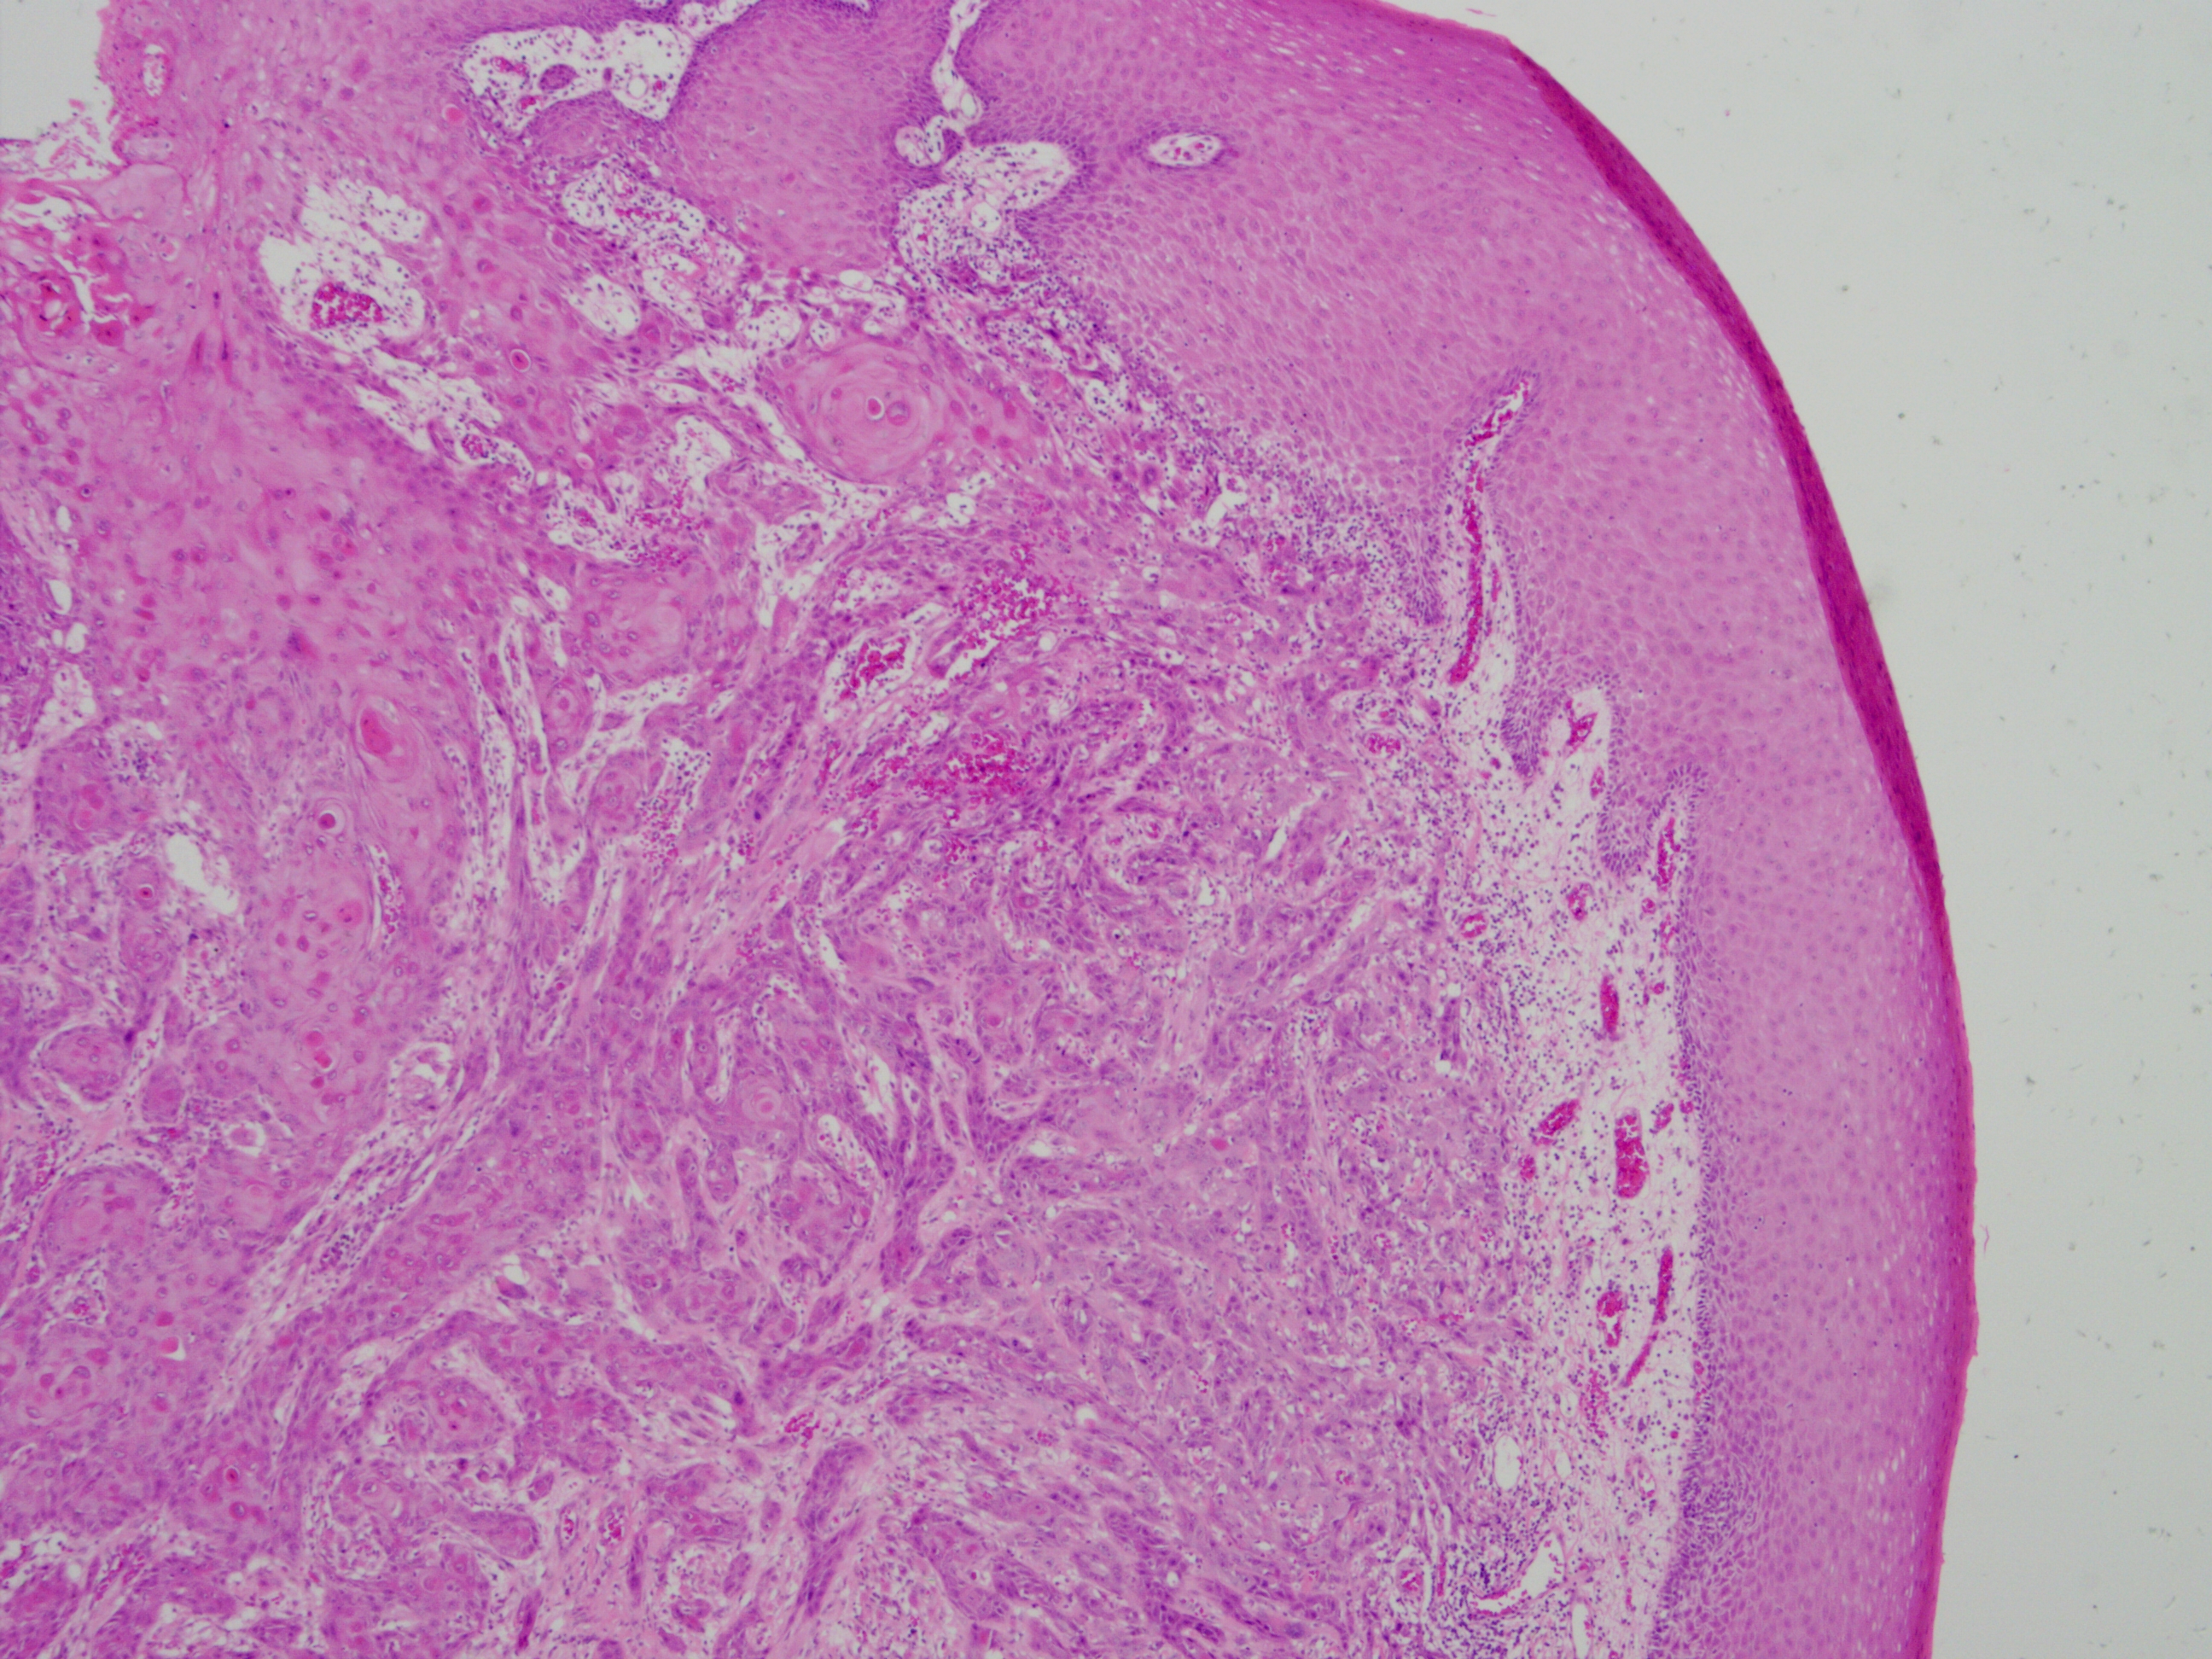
Figure 1. H&E, original magnification ×40.
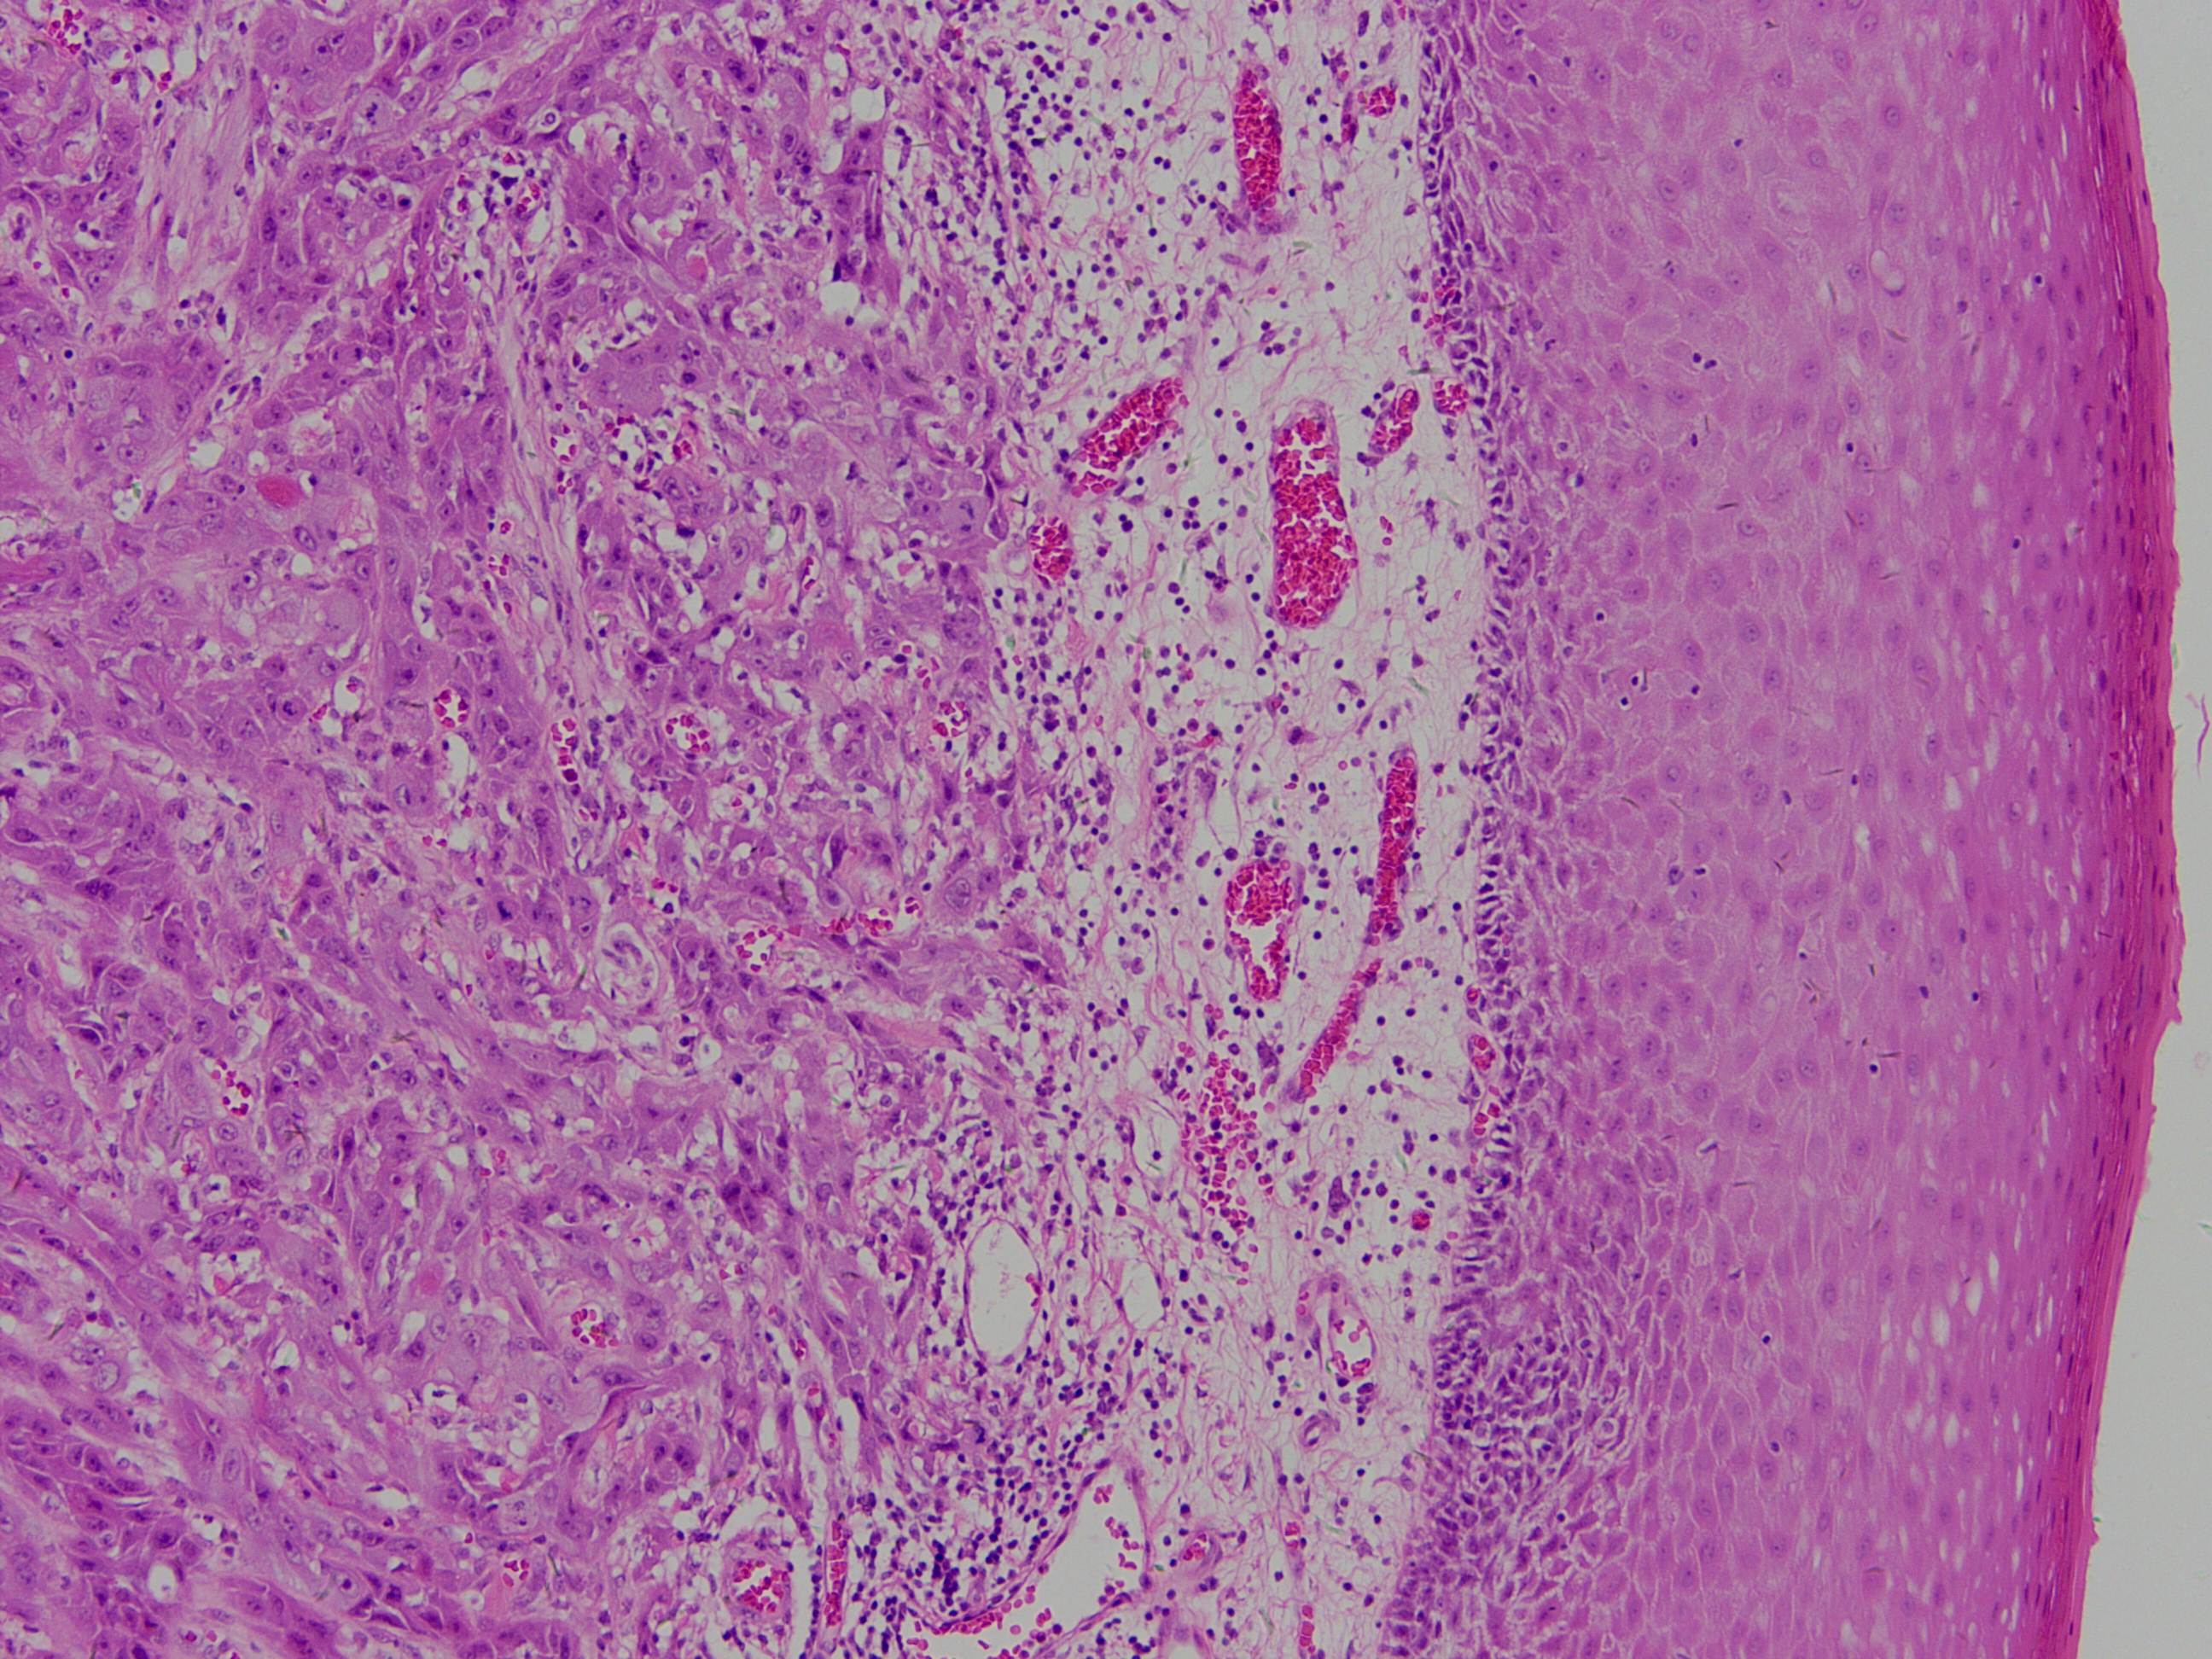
Figure 2. H&E, original magnification ×100.
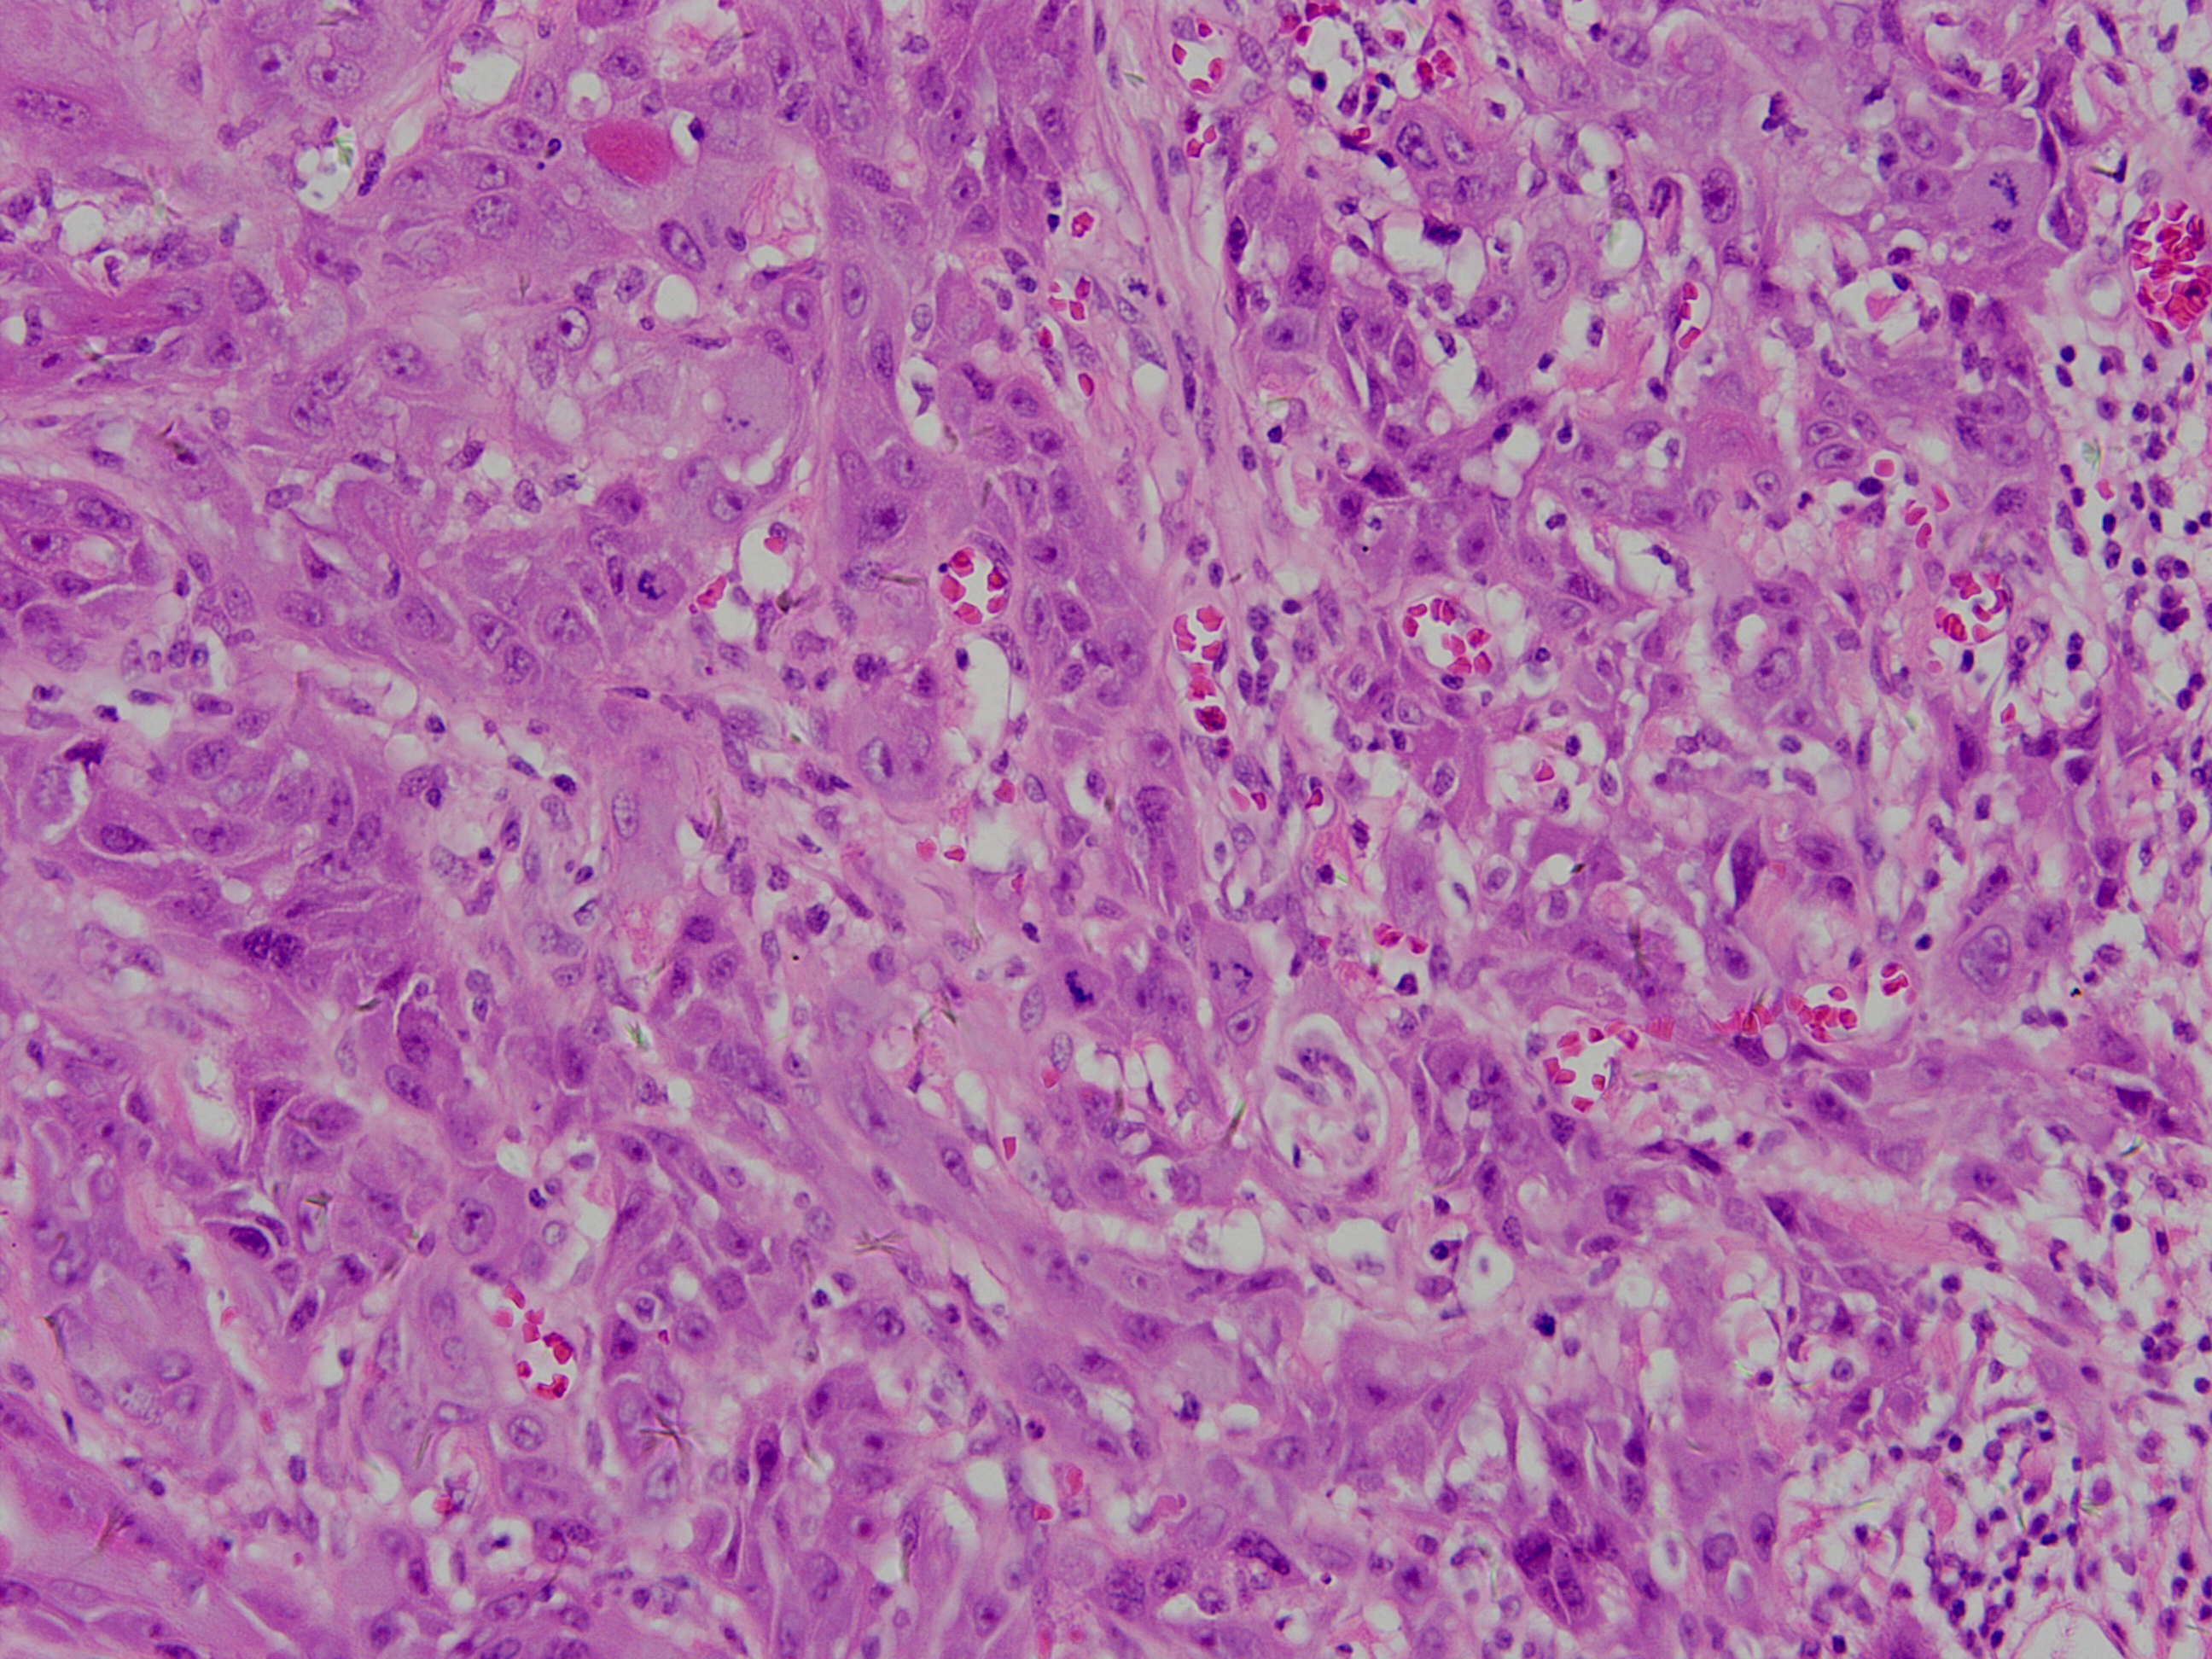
Figure 3. H&E, original magnification ×200.
Paraffin section from the tongue, H&E: three microscope photos from the lesion.
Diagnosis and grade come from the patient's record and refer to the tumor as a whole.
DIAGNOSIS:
Poorly differentiated squamous cell carcinoma (G3).